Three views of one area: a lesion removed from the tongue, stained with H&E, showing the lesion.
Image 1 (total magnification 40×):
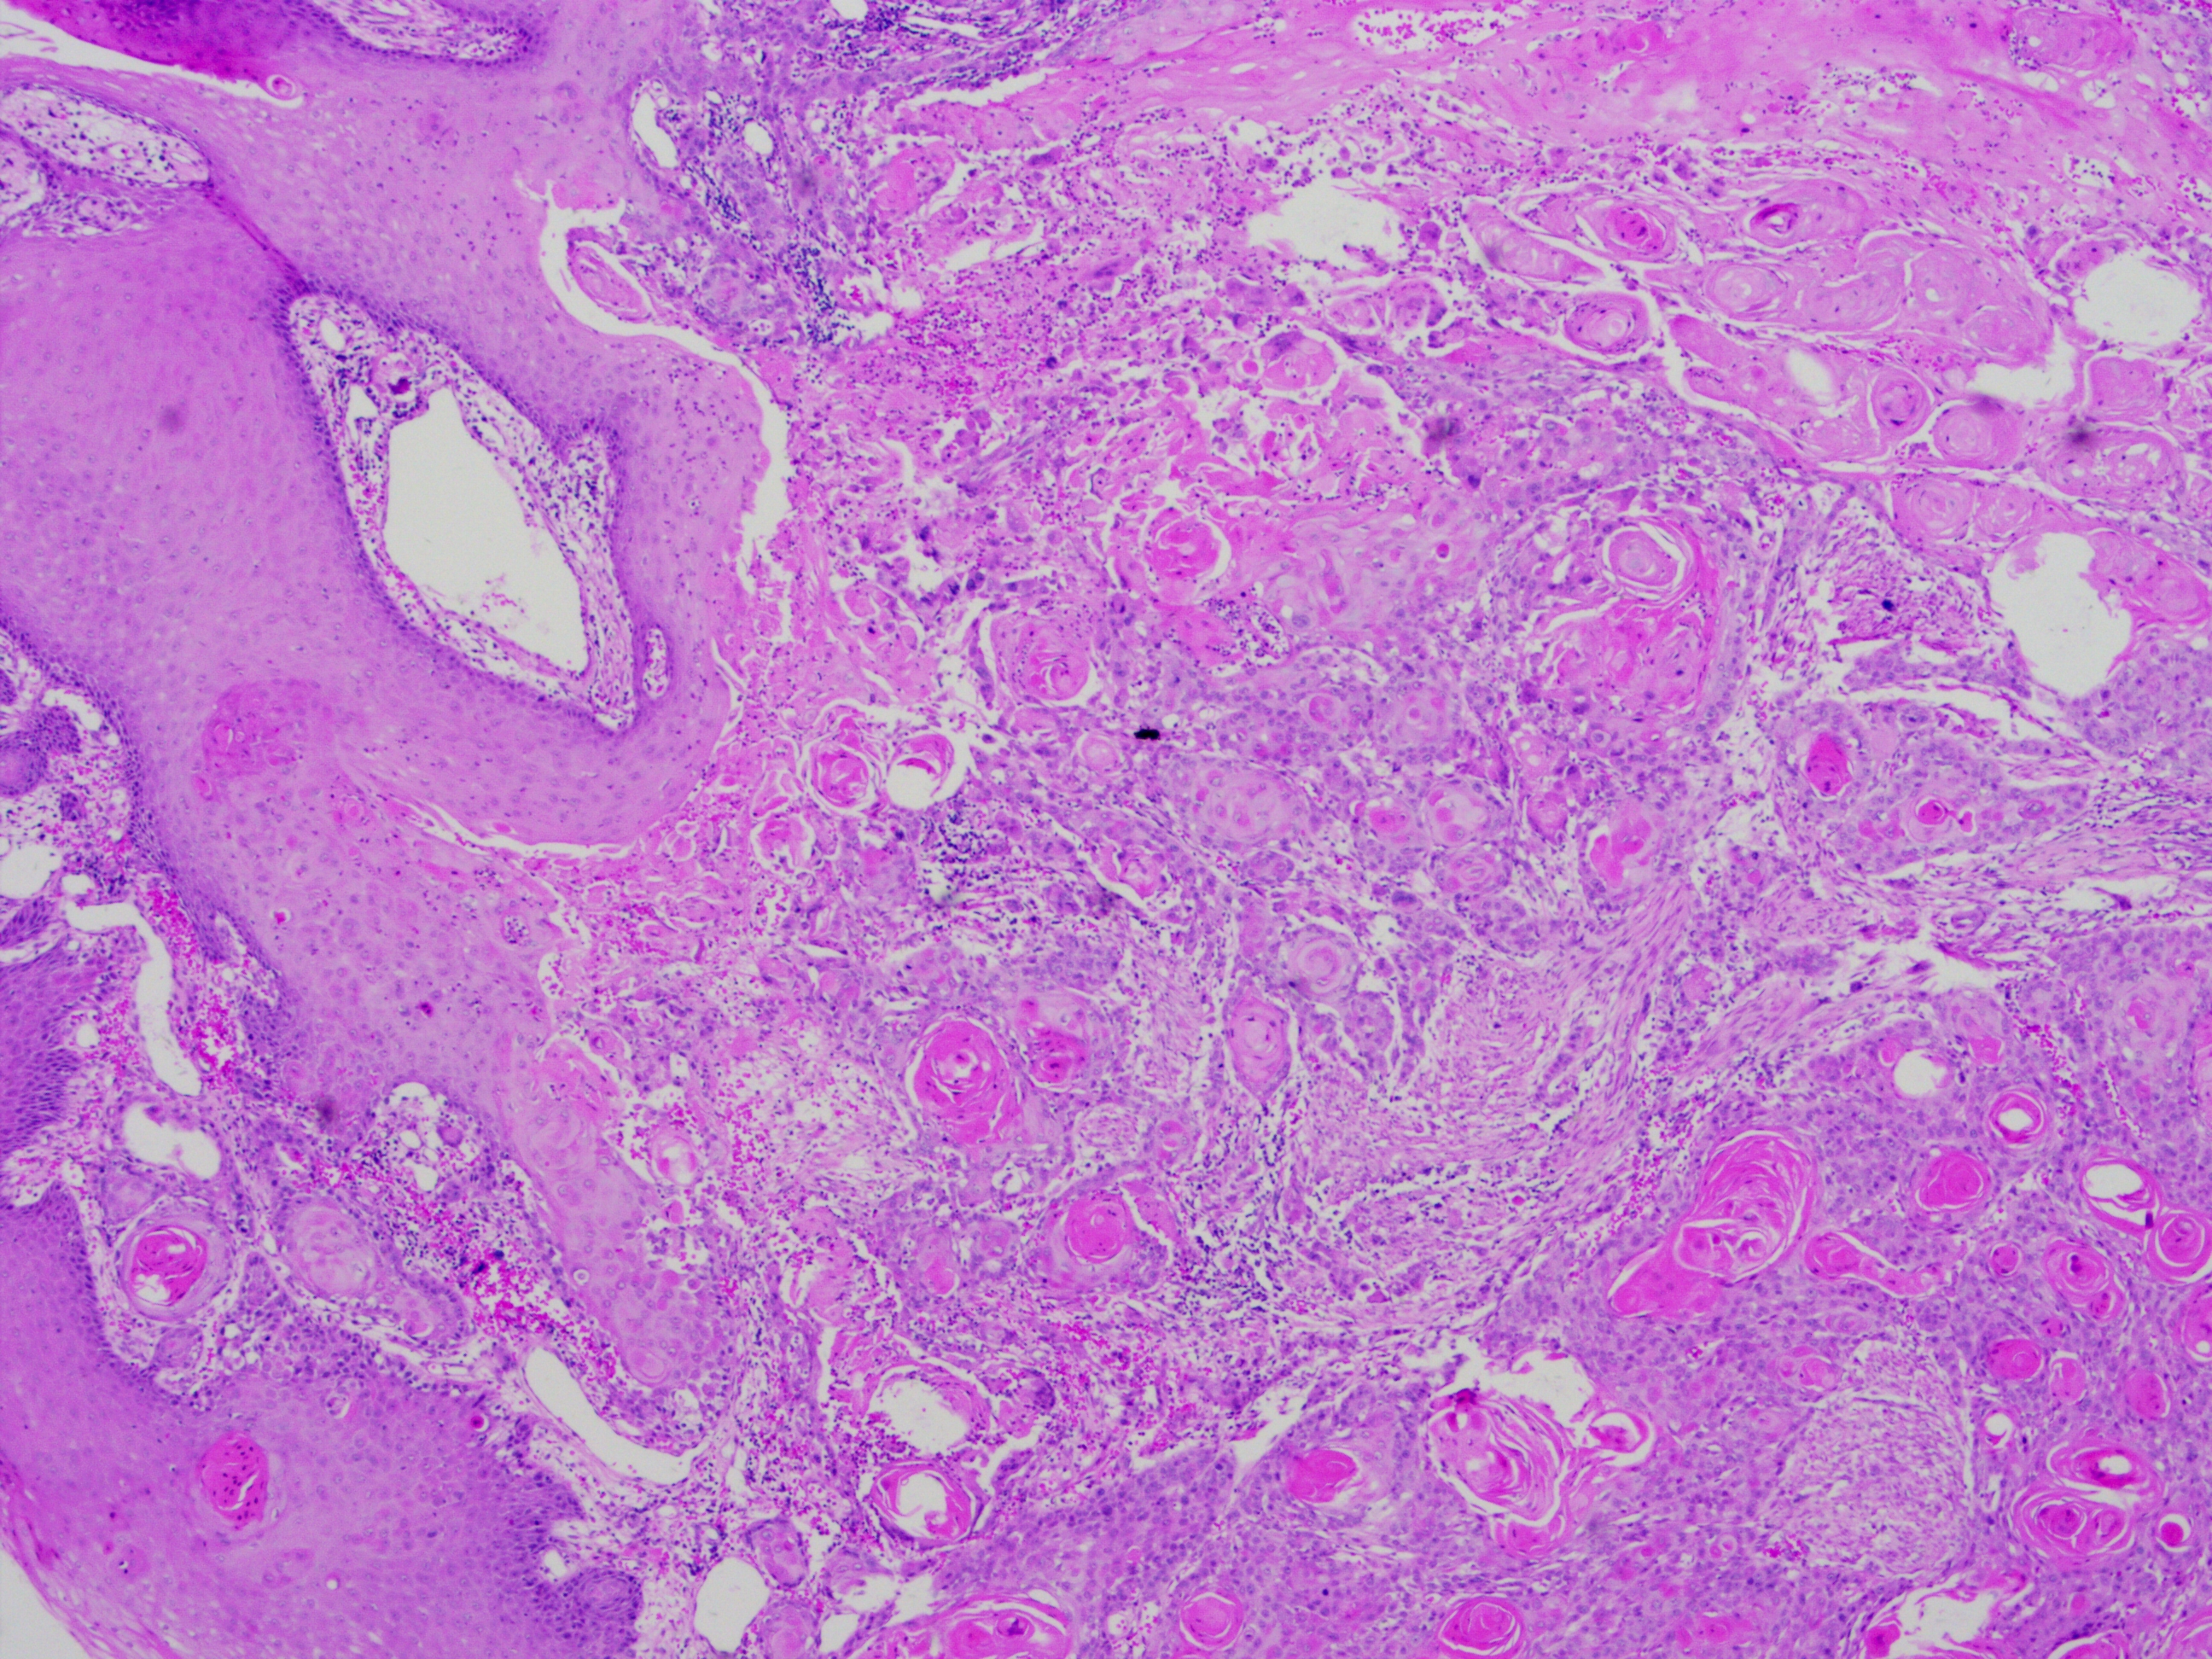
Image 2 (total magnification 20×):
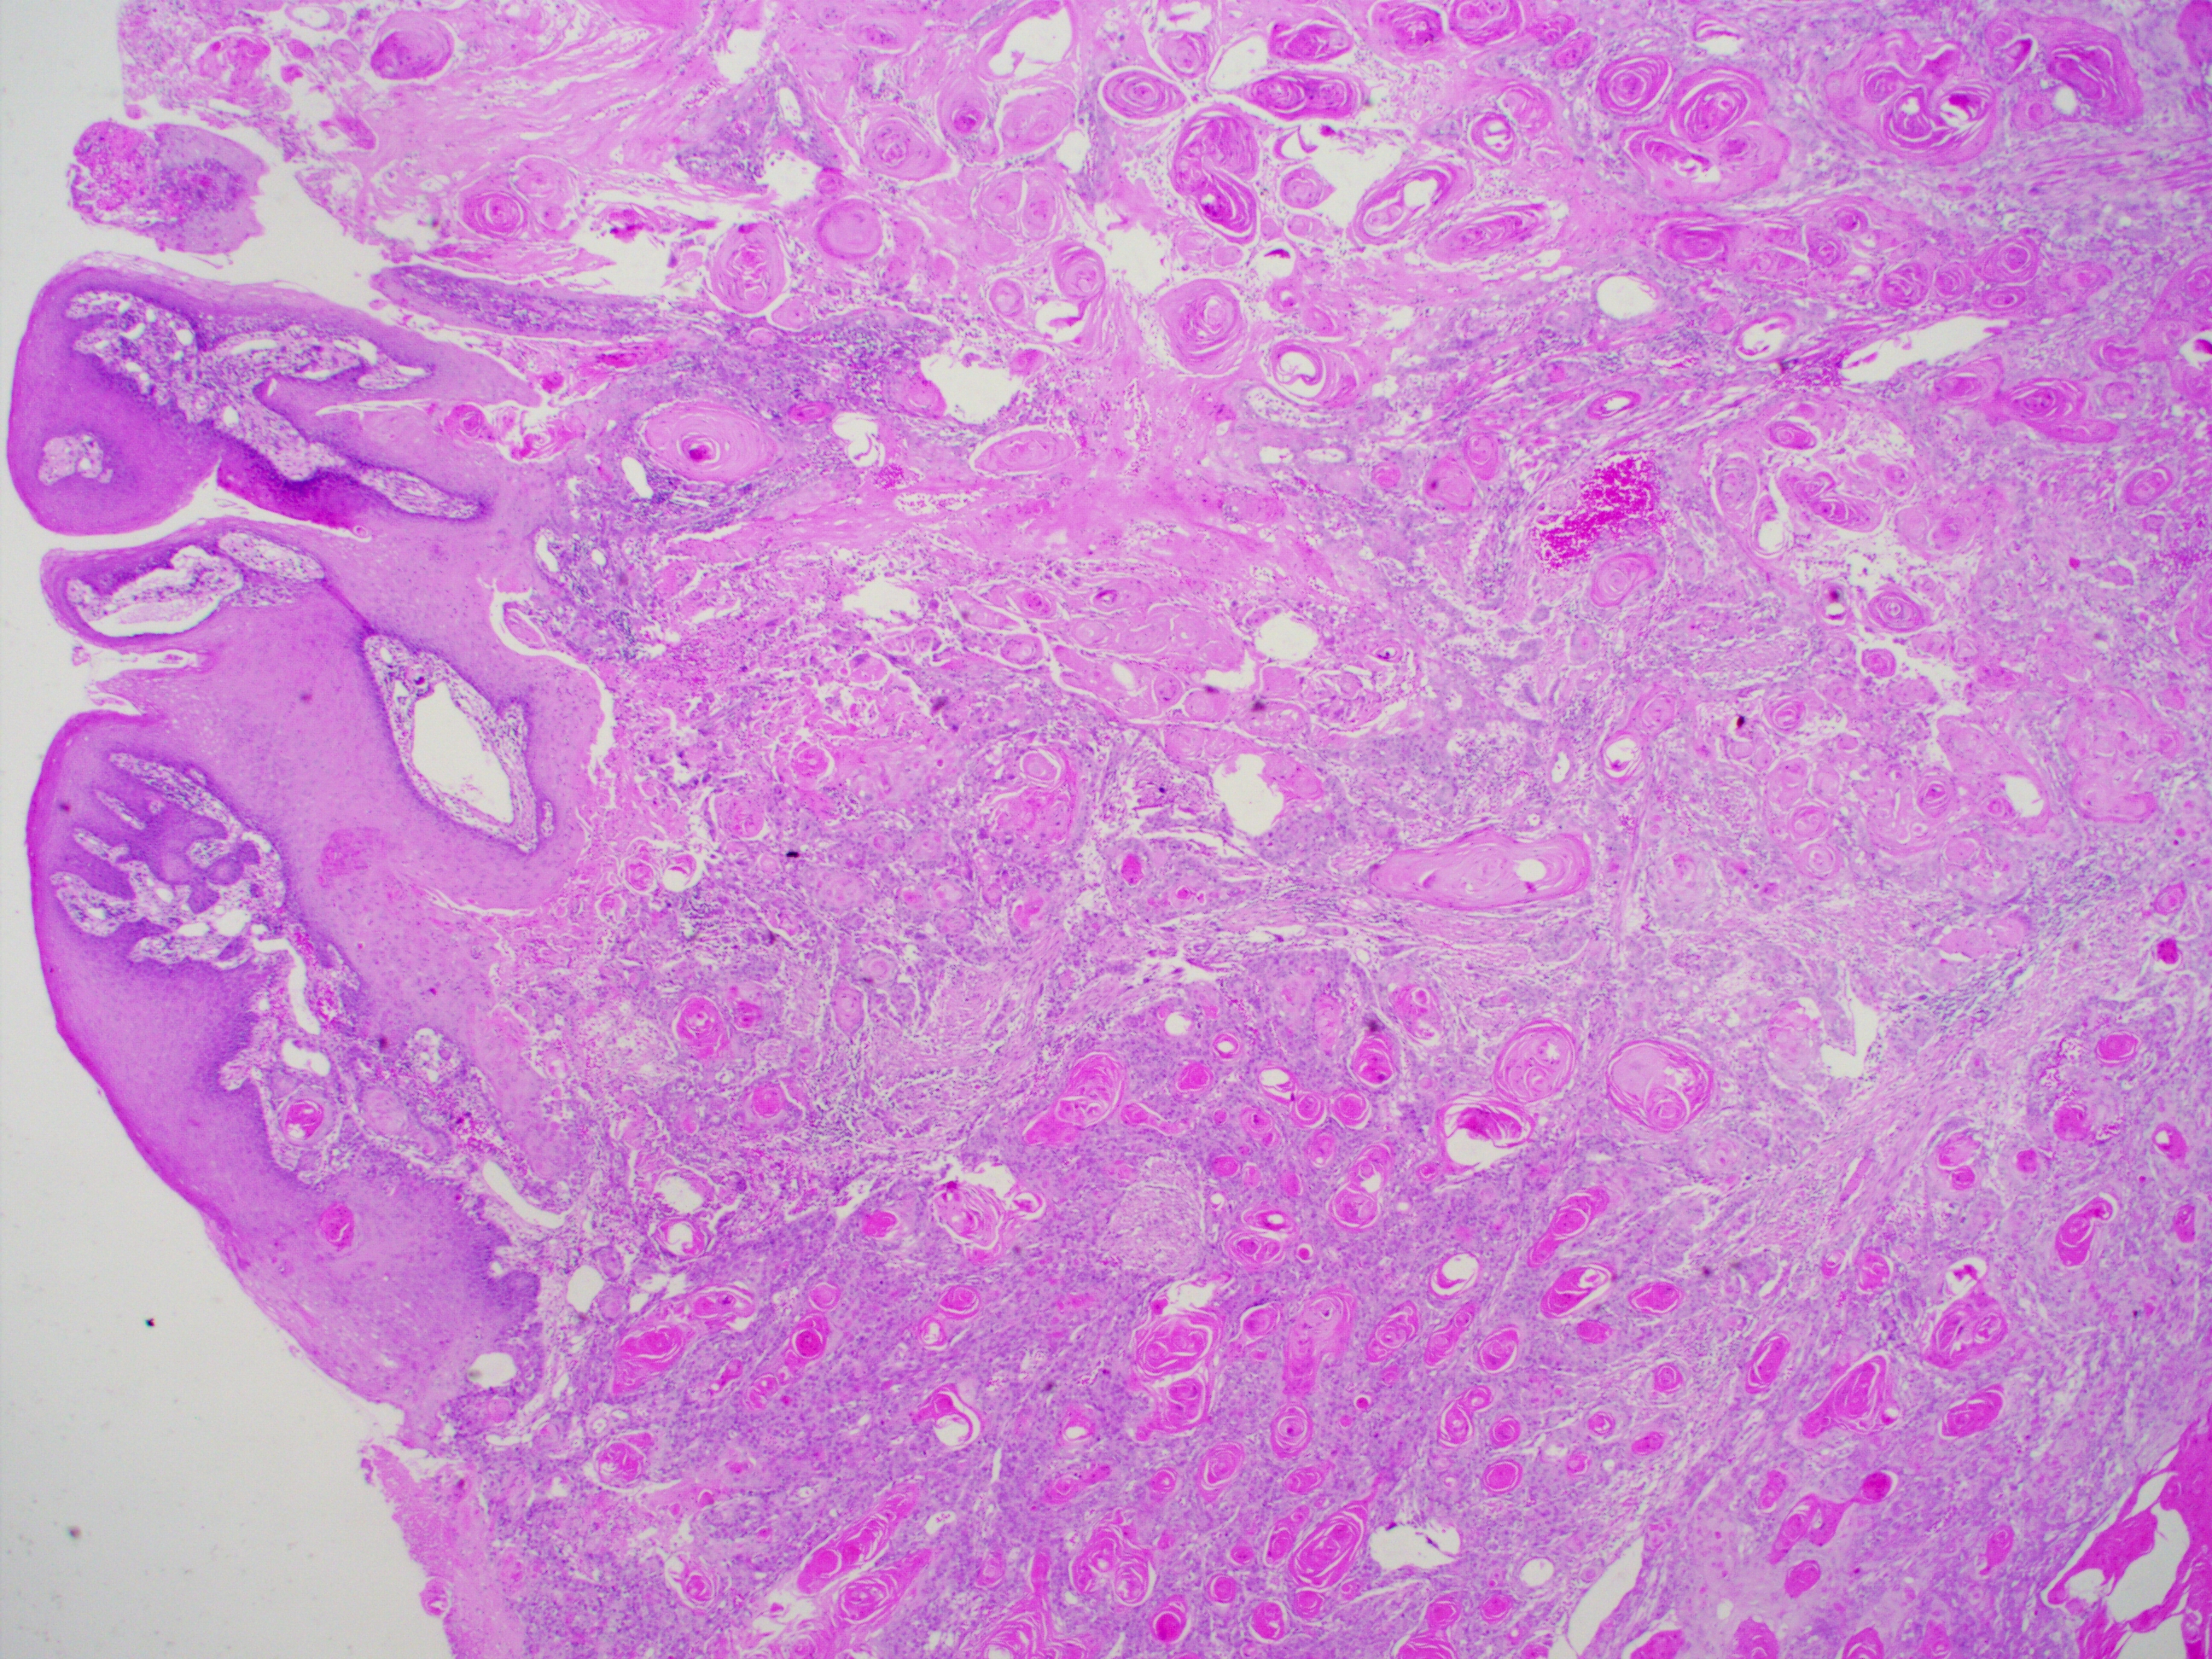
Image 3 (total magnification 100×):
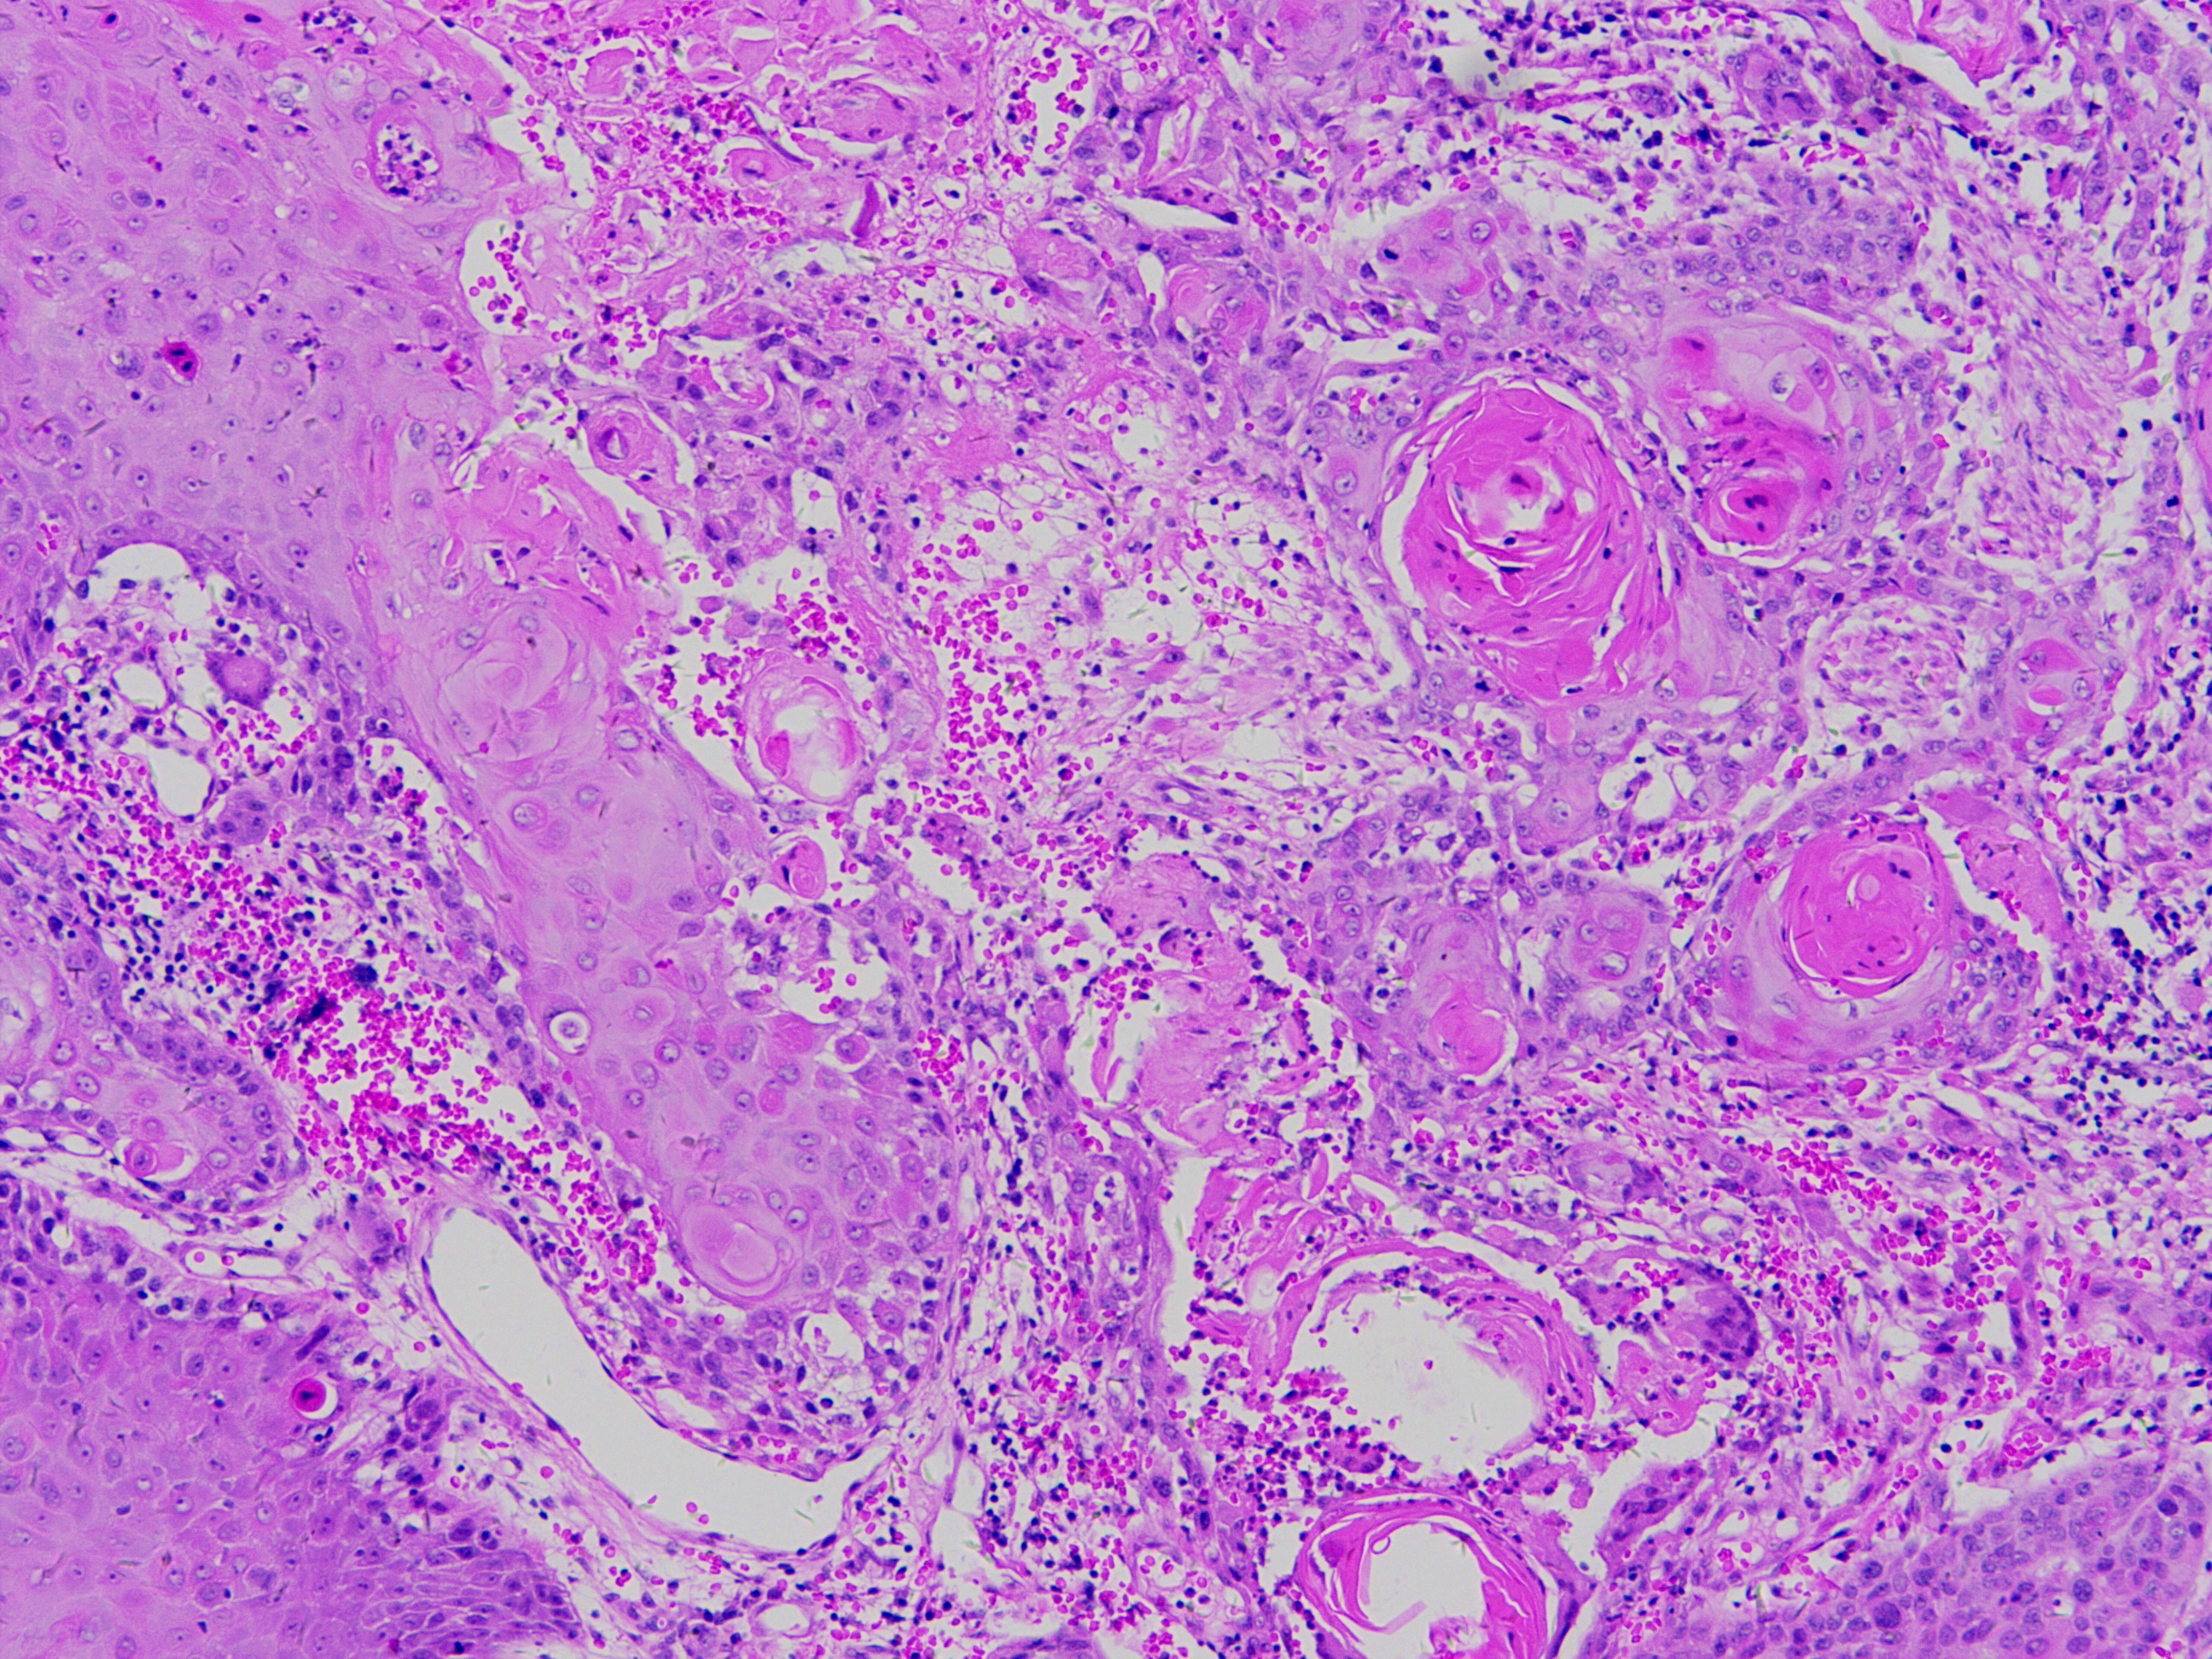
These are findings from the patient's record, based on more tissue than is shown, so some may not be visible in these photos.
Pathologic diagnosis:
Well differentiated squamous cell carcinoma of the tongue.
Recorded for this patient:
The record also documents lymph node metastasis. The record shows no intravascular tumor emboli or perineural invasion (PNI). The surgical margin was recorded as clear of tumor.